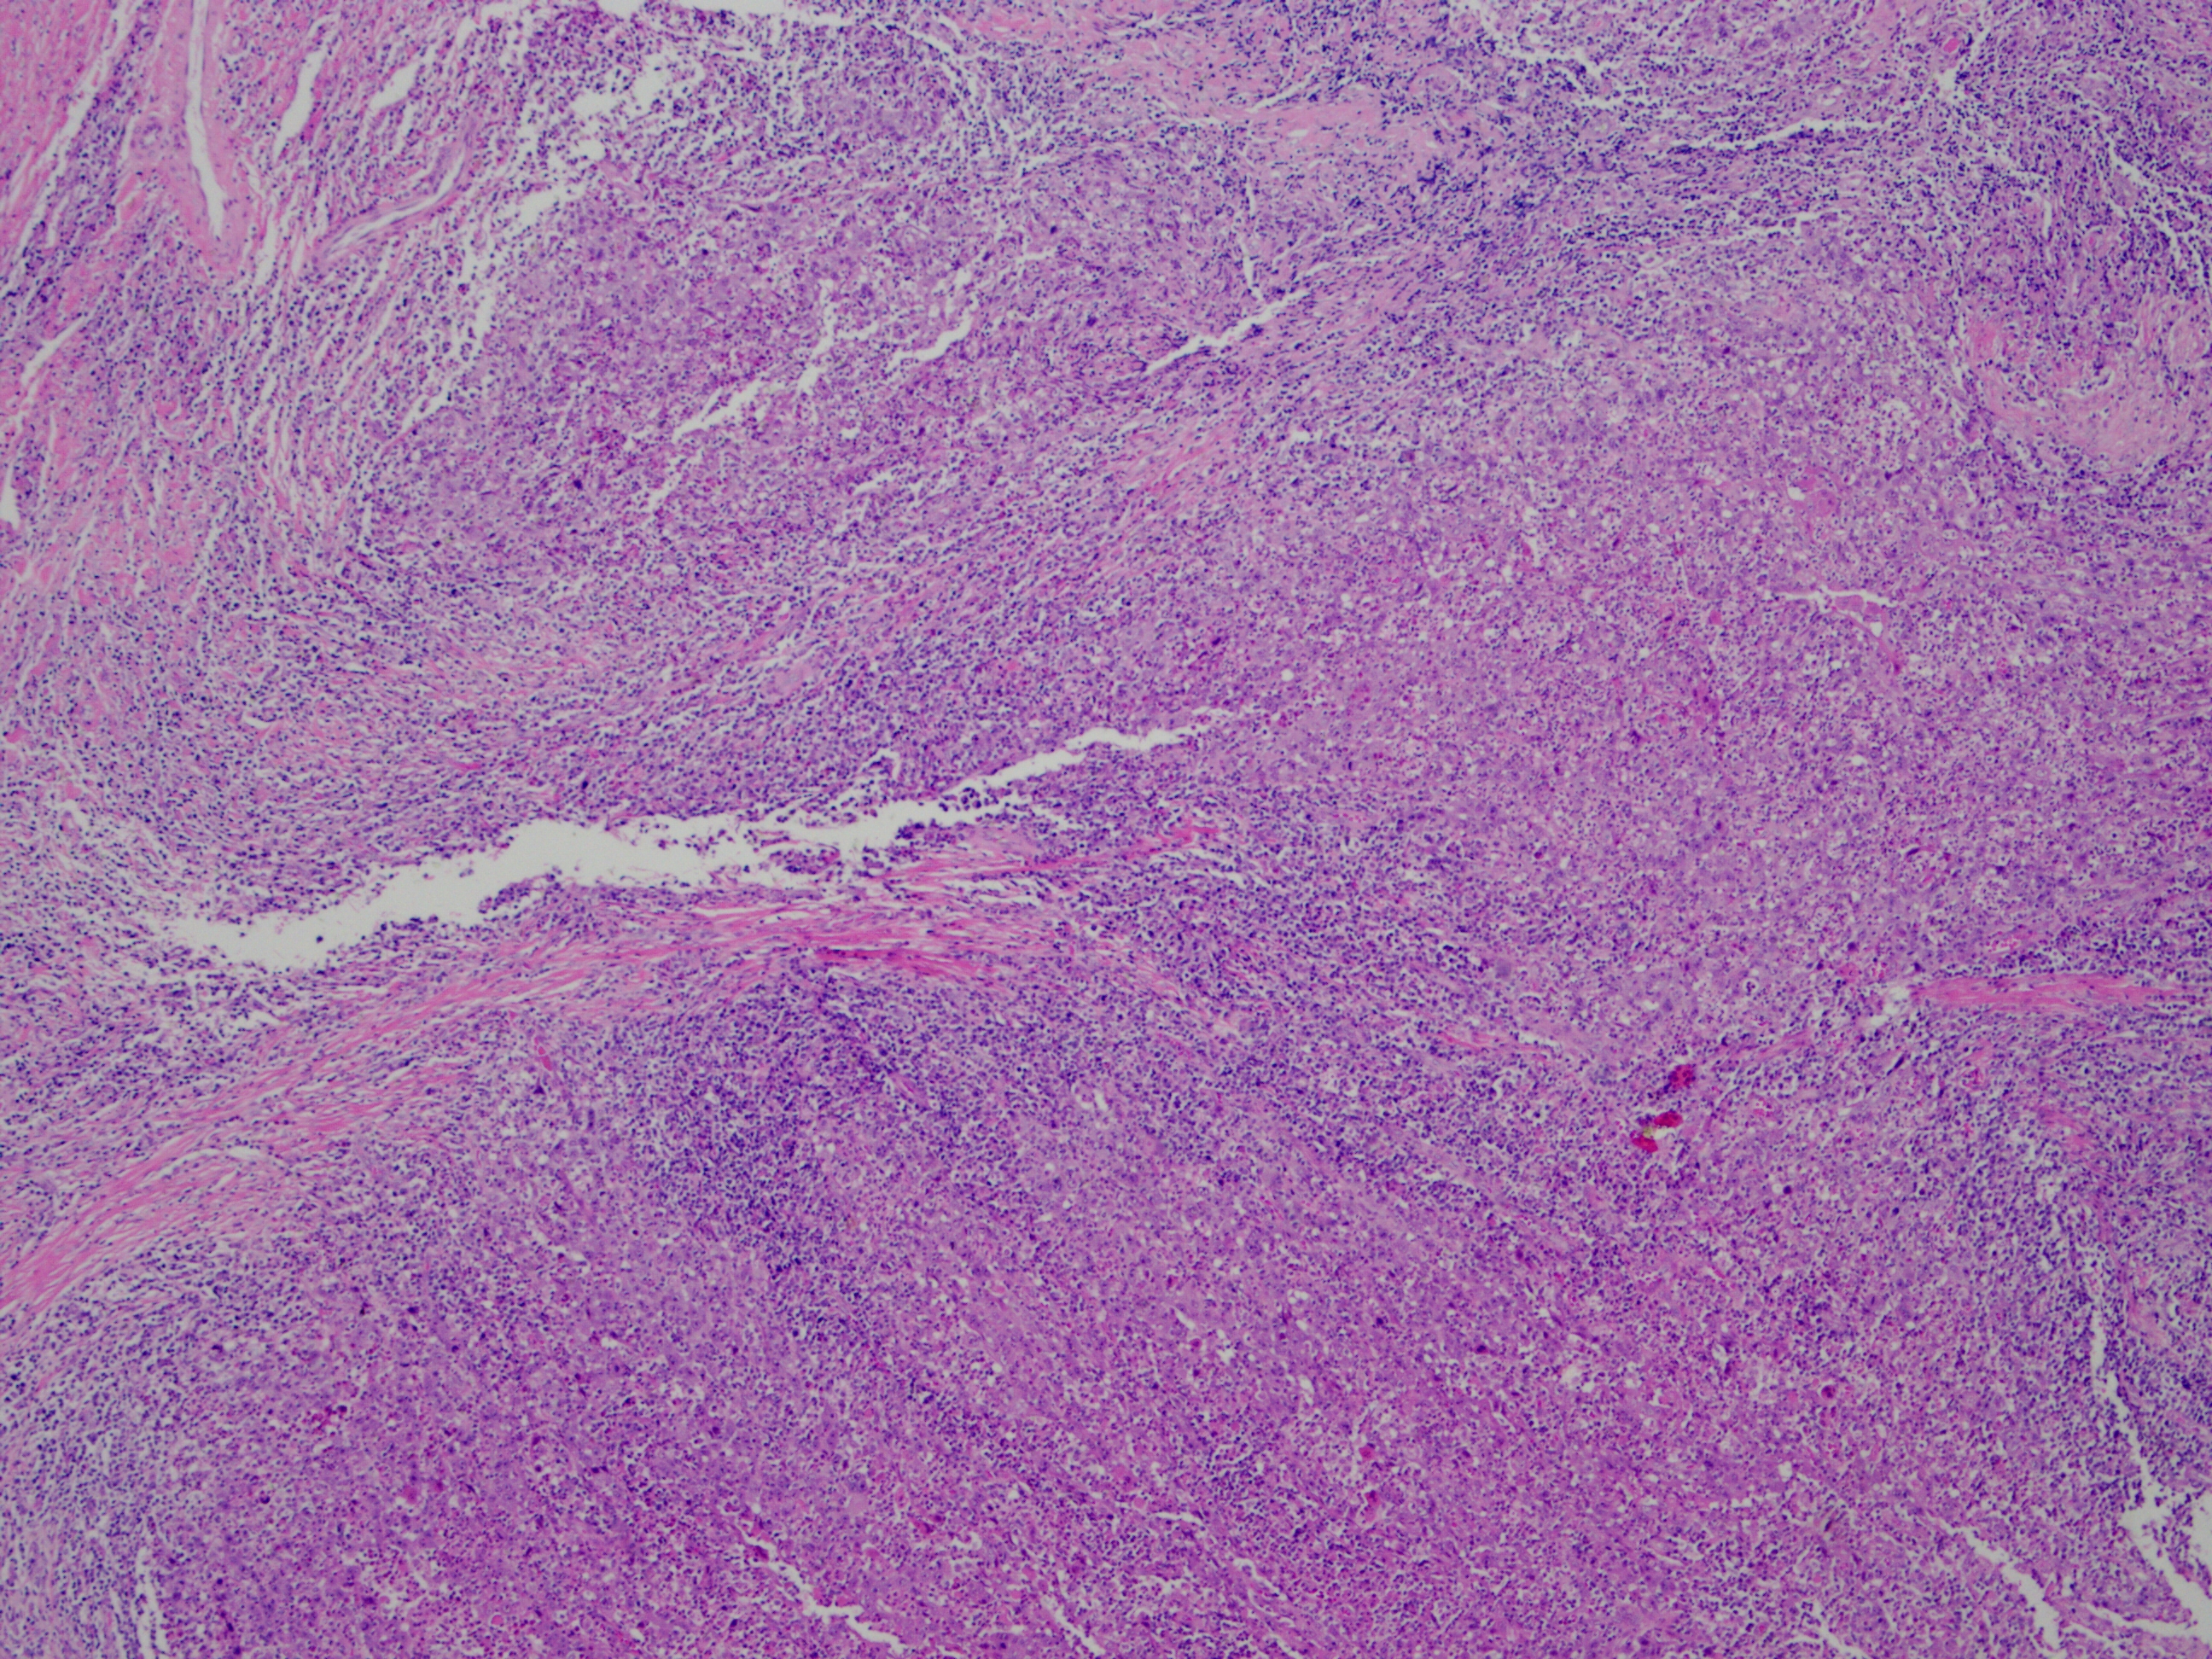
Figure 1. H&E, original magnification ×40.
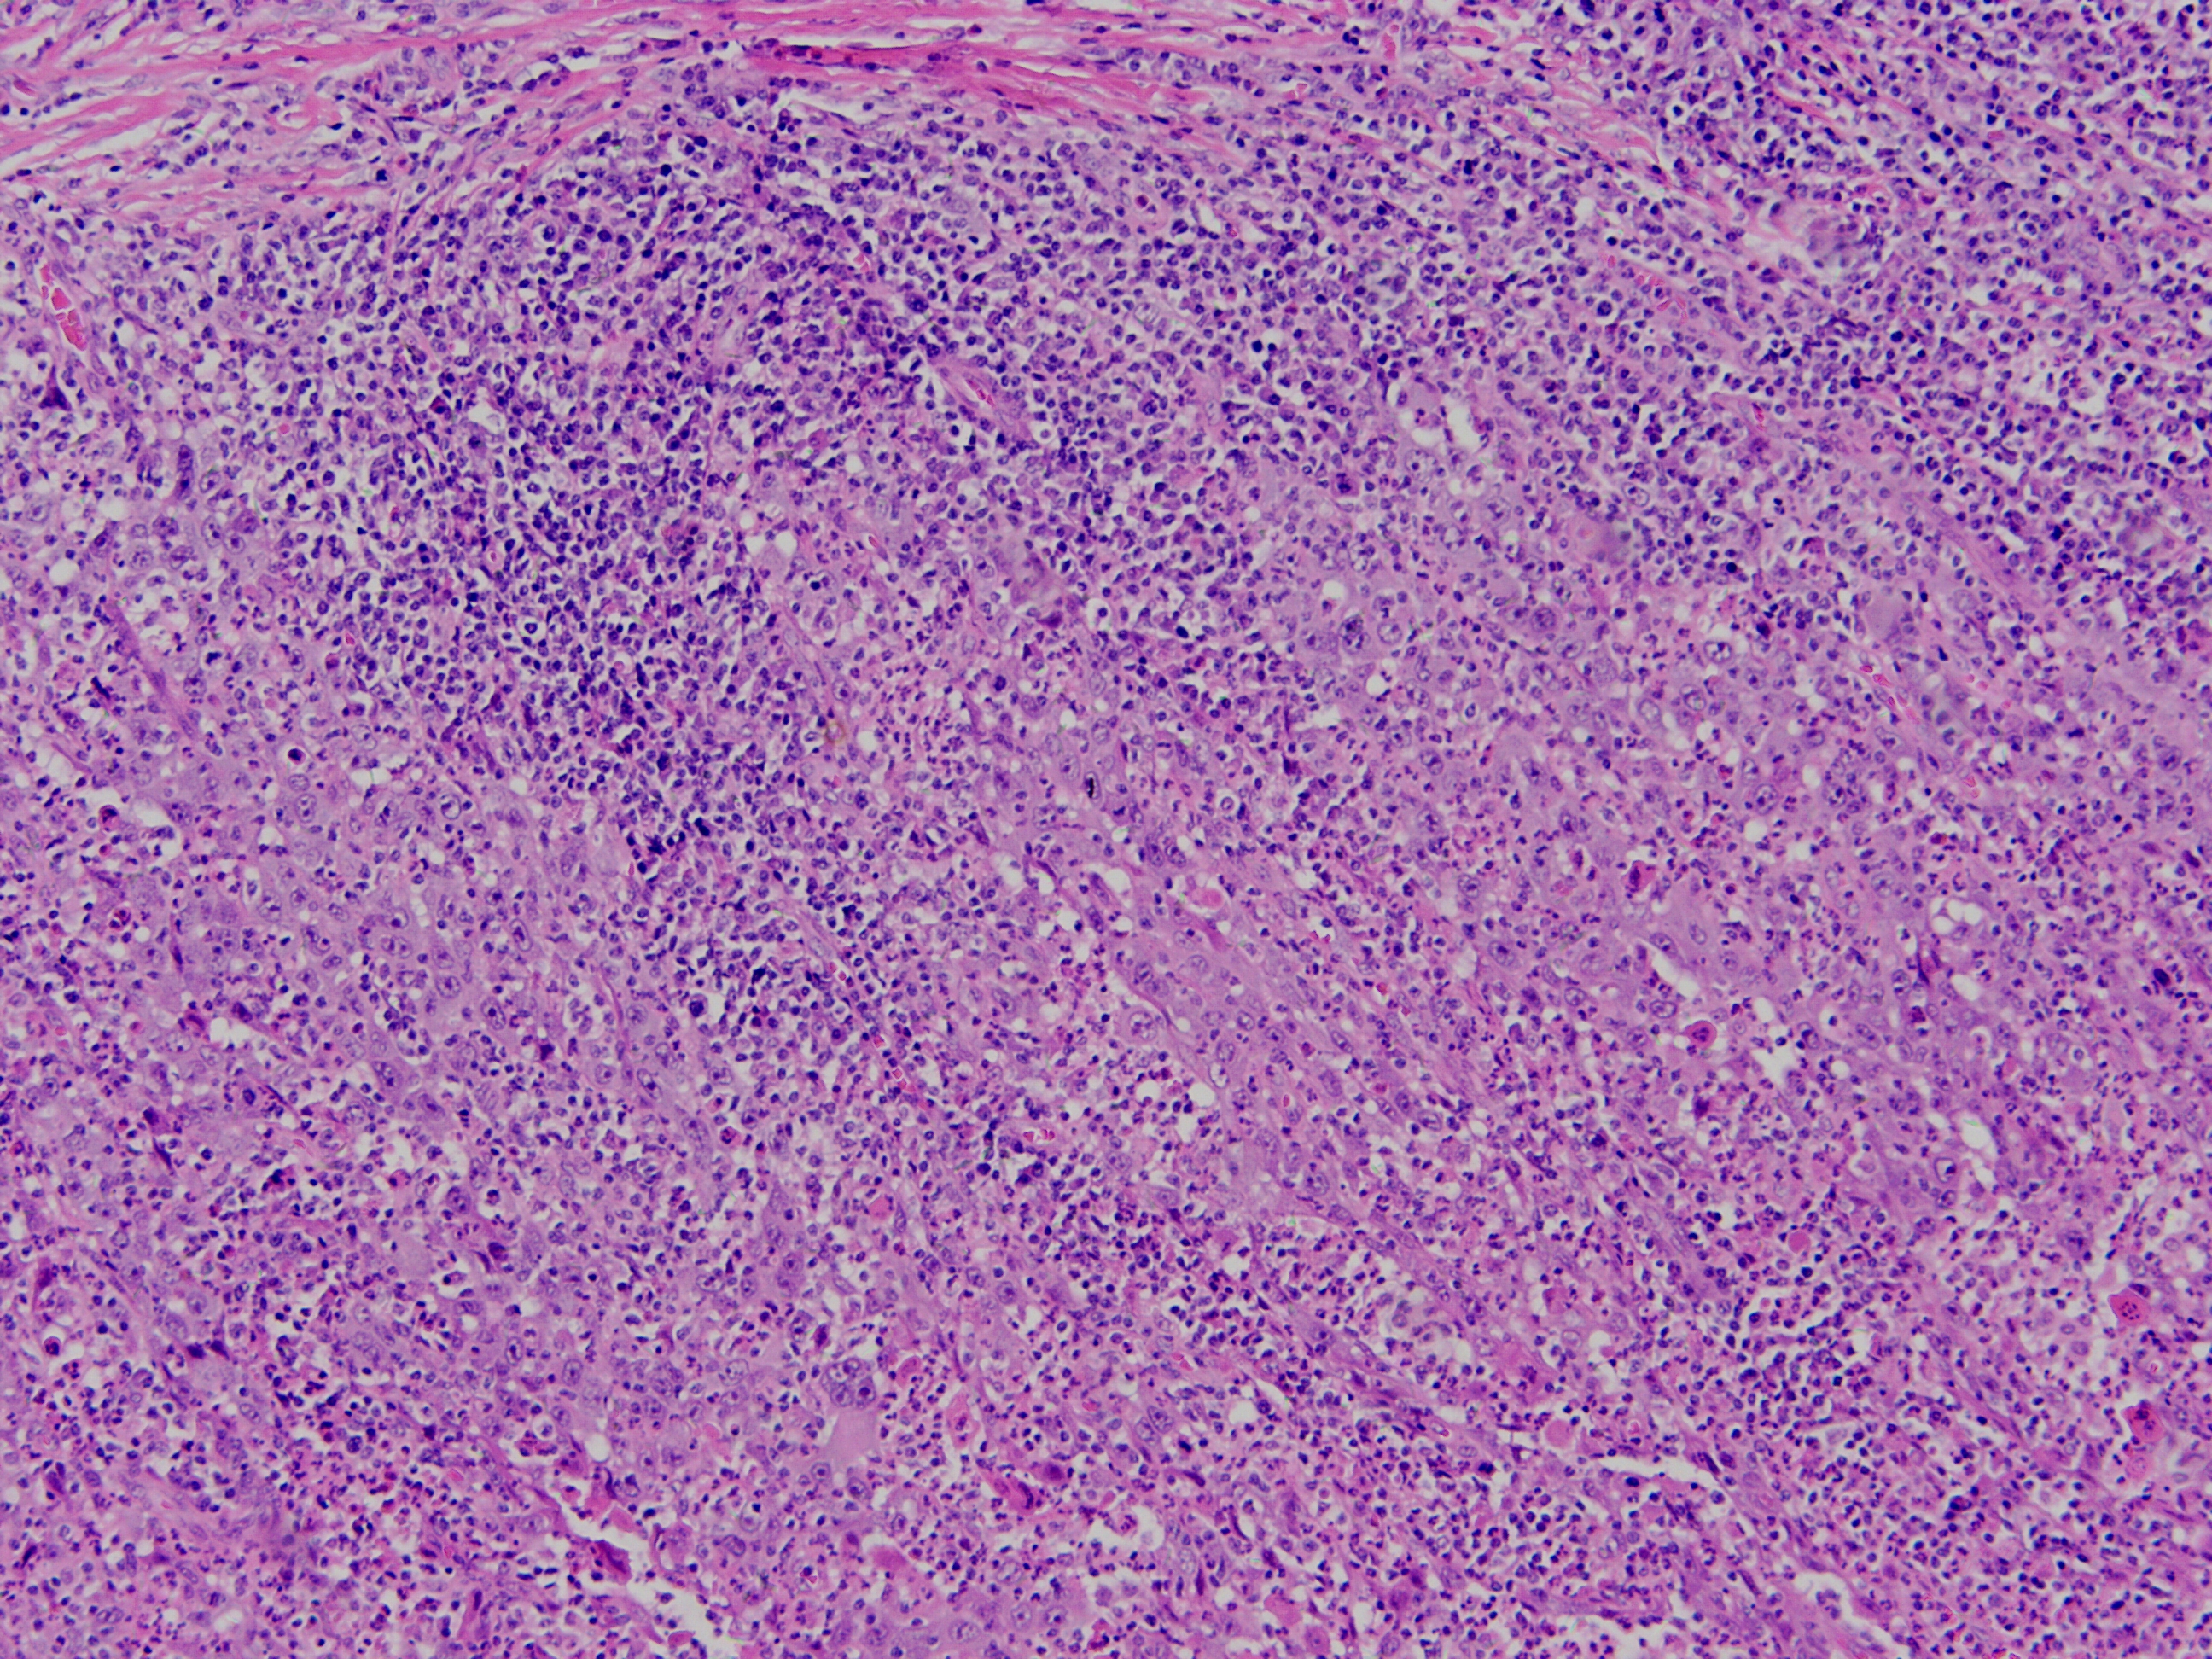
Figure 2. H&E, original magnification ×100.
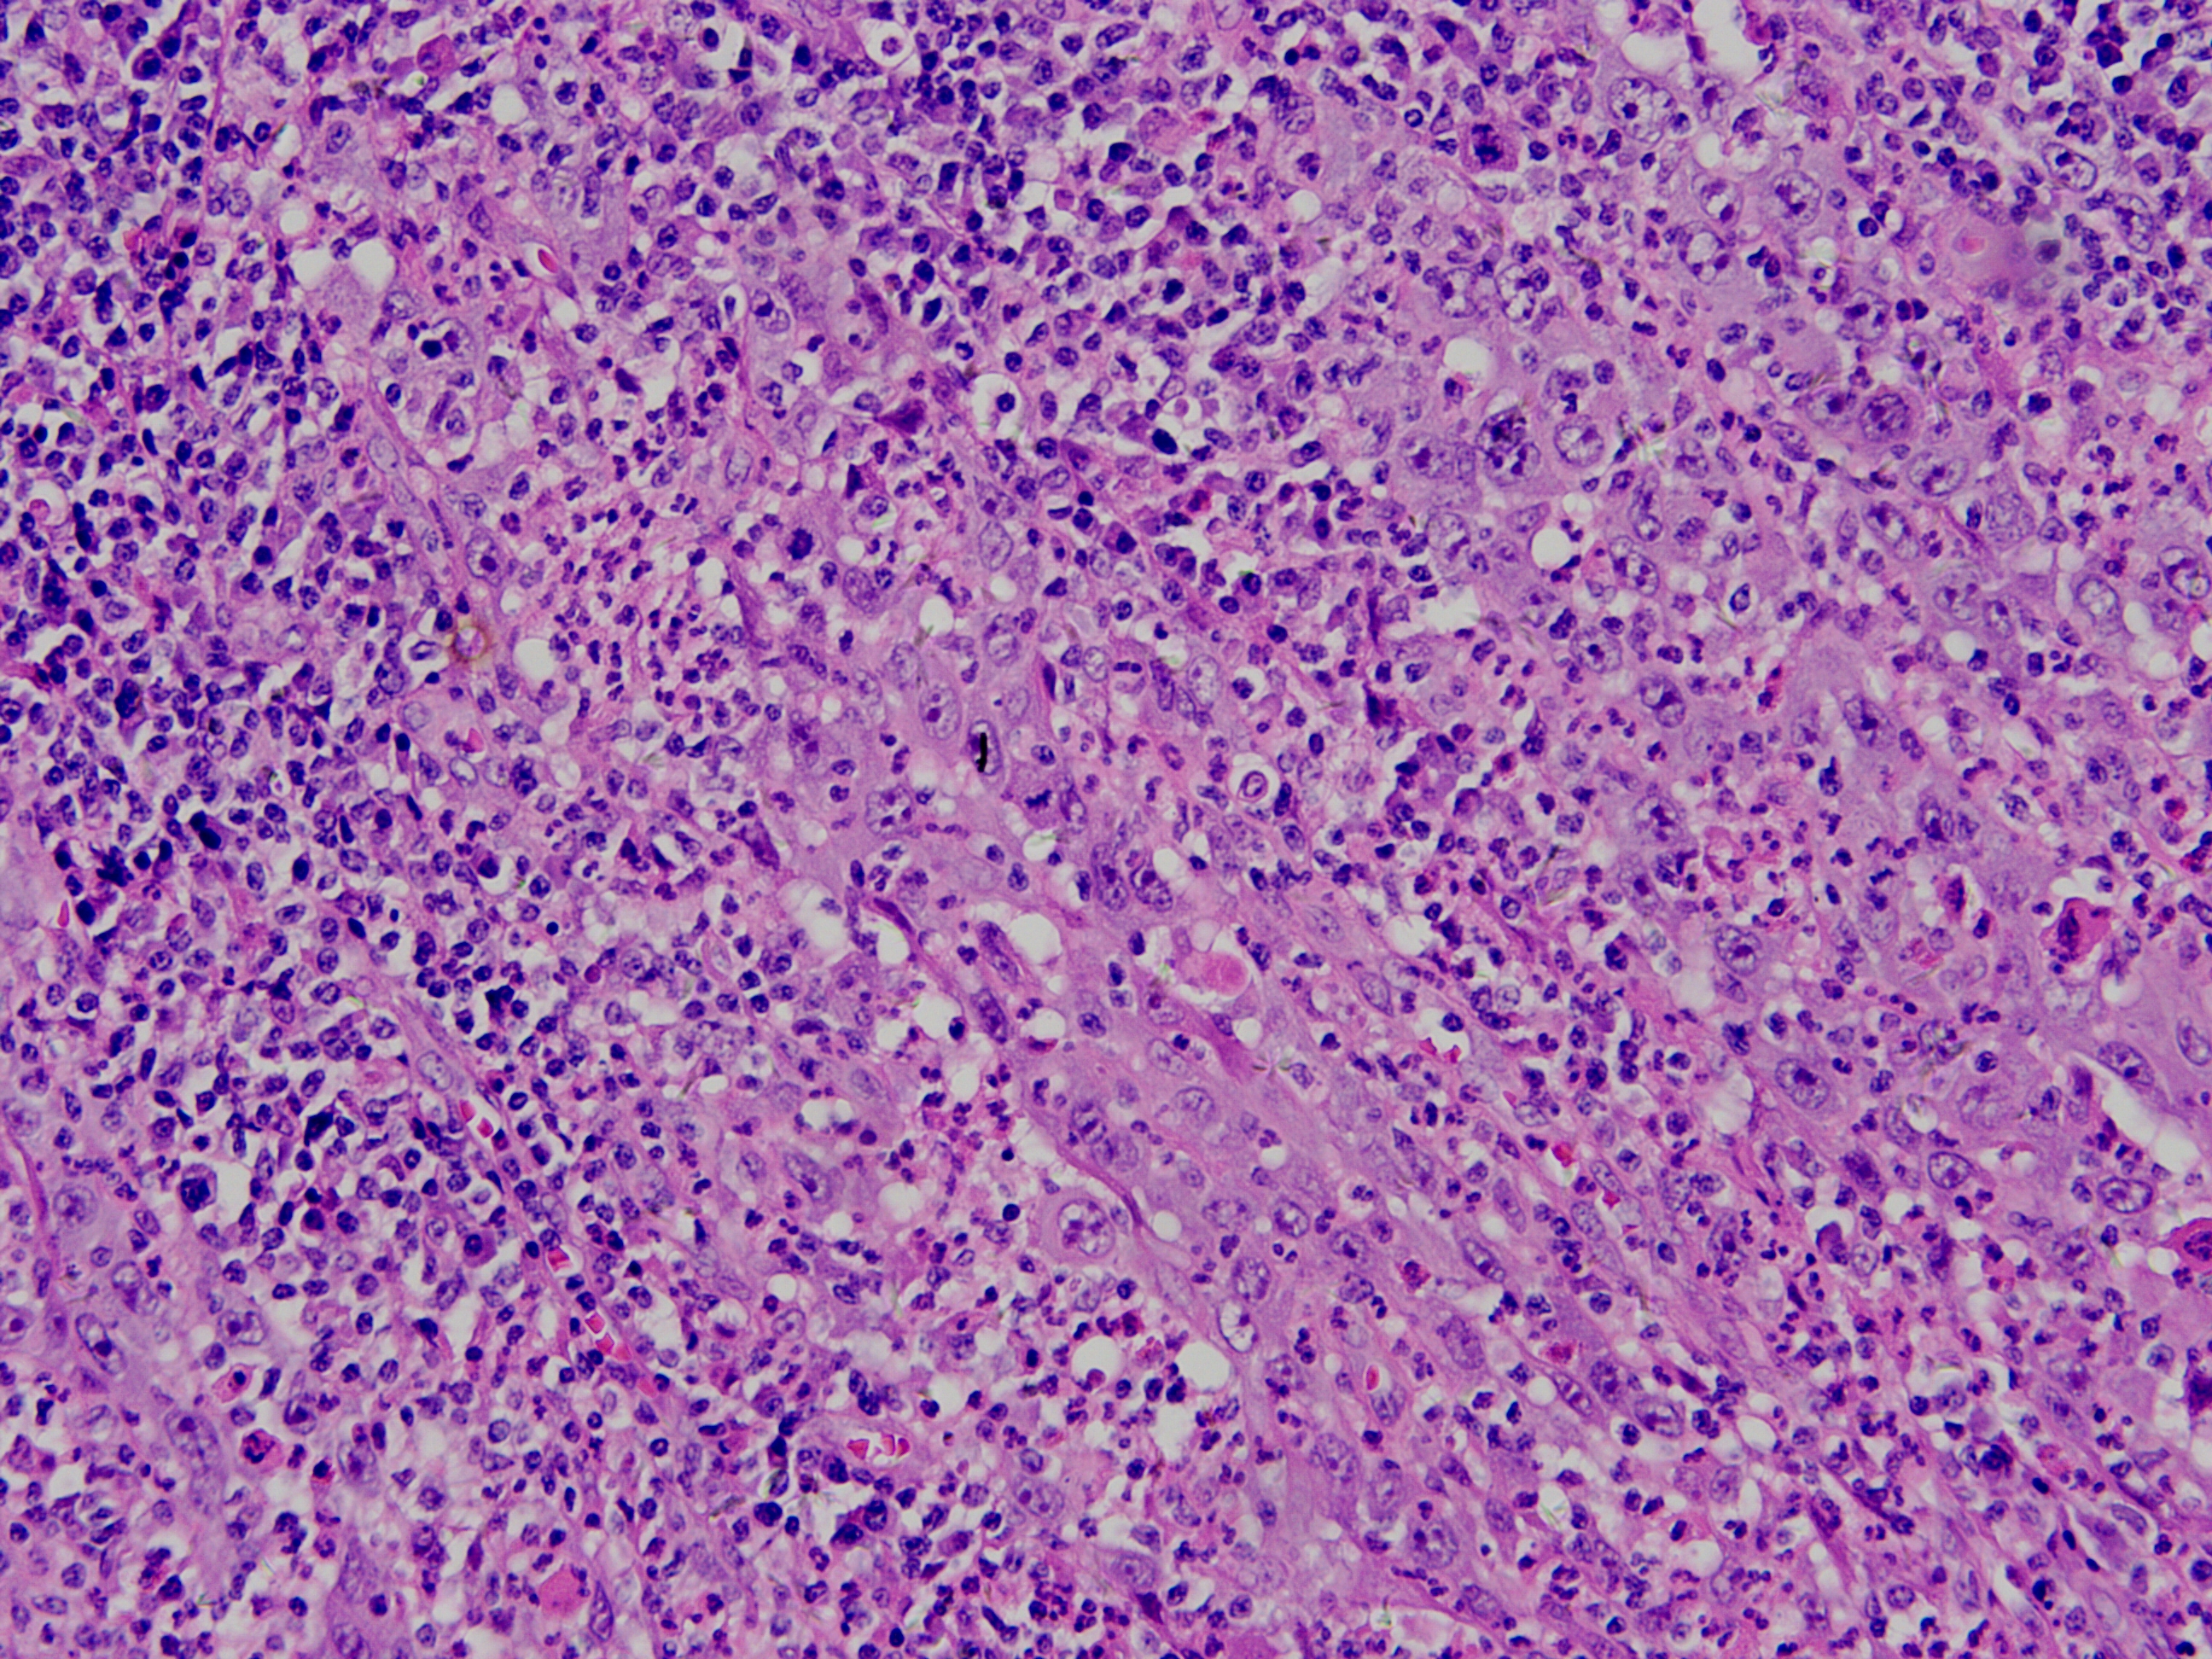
Figure 3. H&E, original magnification ×200.
Histology of a lesion of the gingiva or jaw (H&E). The pathologist photographed the central part of the tumor.
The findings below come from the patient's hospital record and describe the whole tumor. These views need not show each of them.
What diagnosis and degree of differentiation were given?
Squamous cell carcinoma, poorly differentiated.
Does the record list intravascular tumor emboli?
No.
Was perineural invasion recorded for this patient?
No.
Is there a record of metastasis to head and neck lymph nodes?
No.
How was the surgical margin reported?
Clear of tumor.